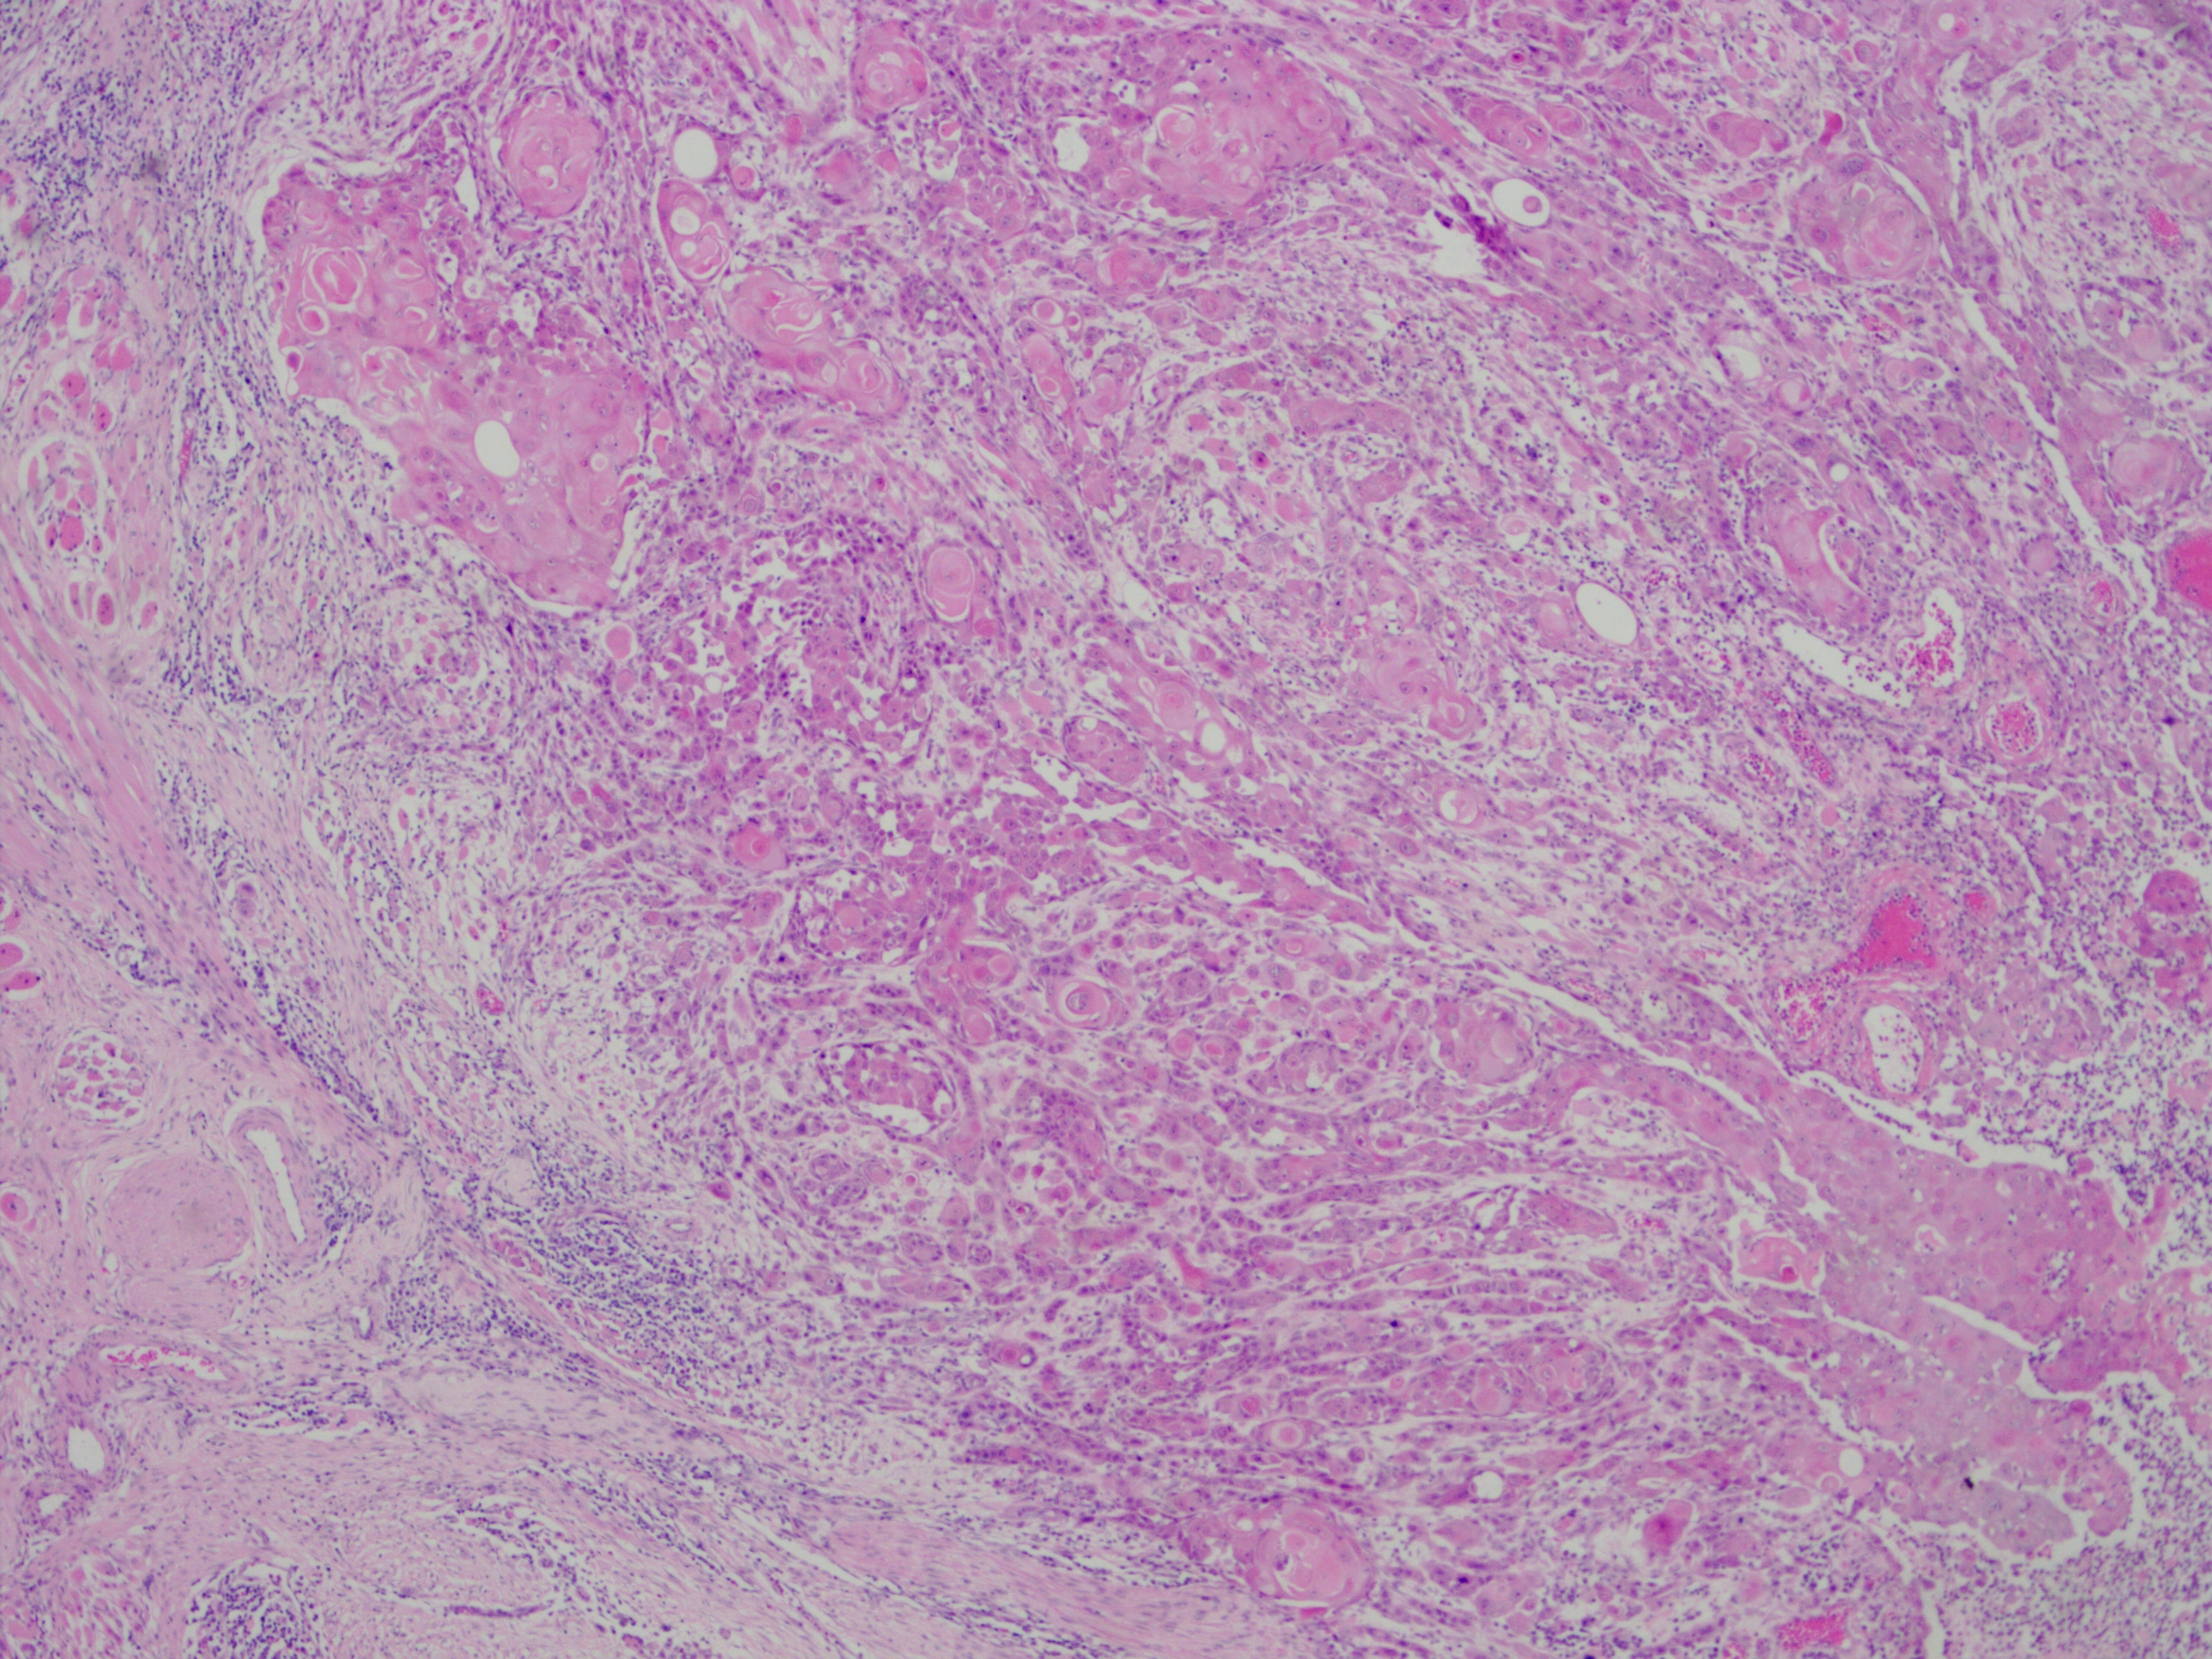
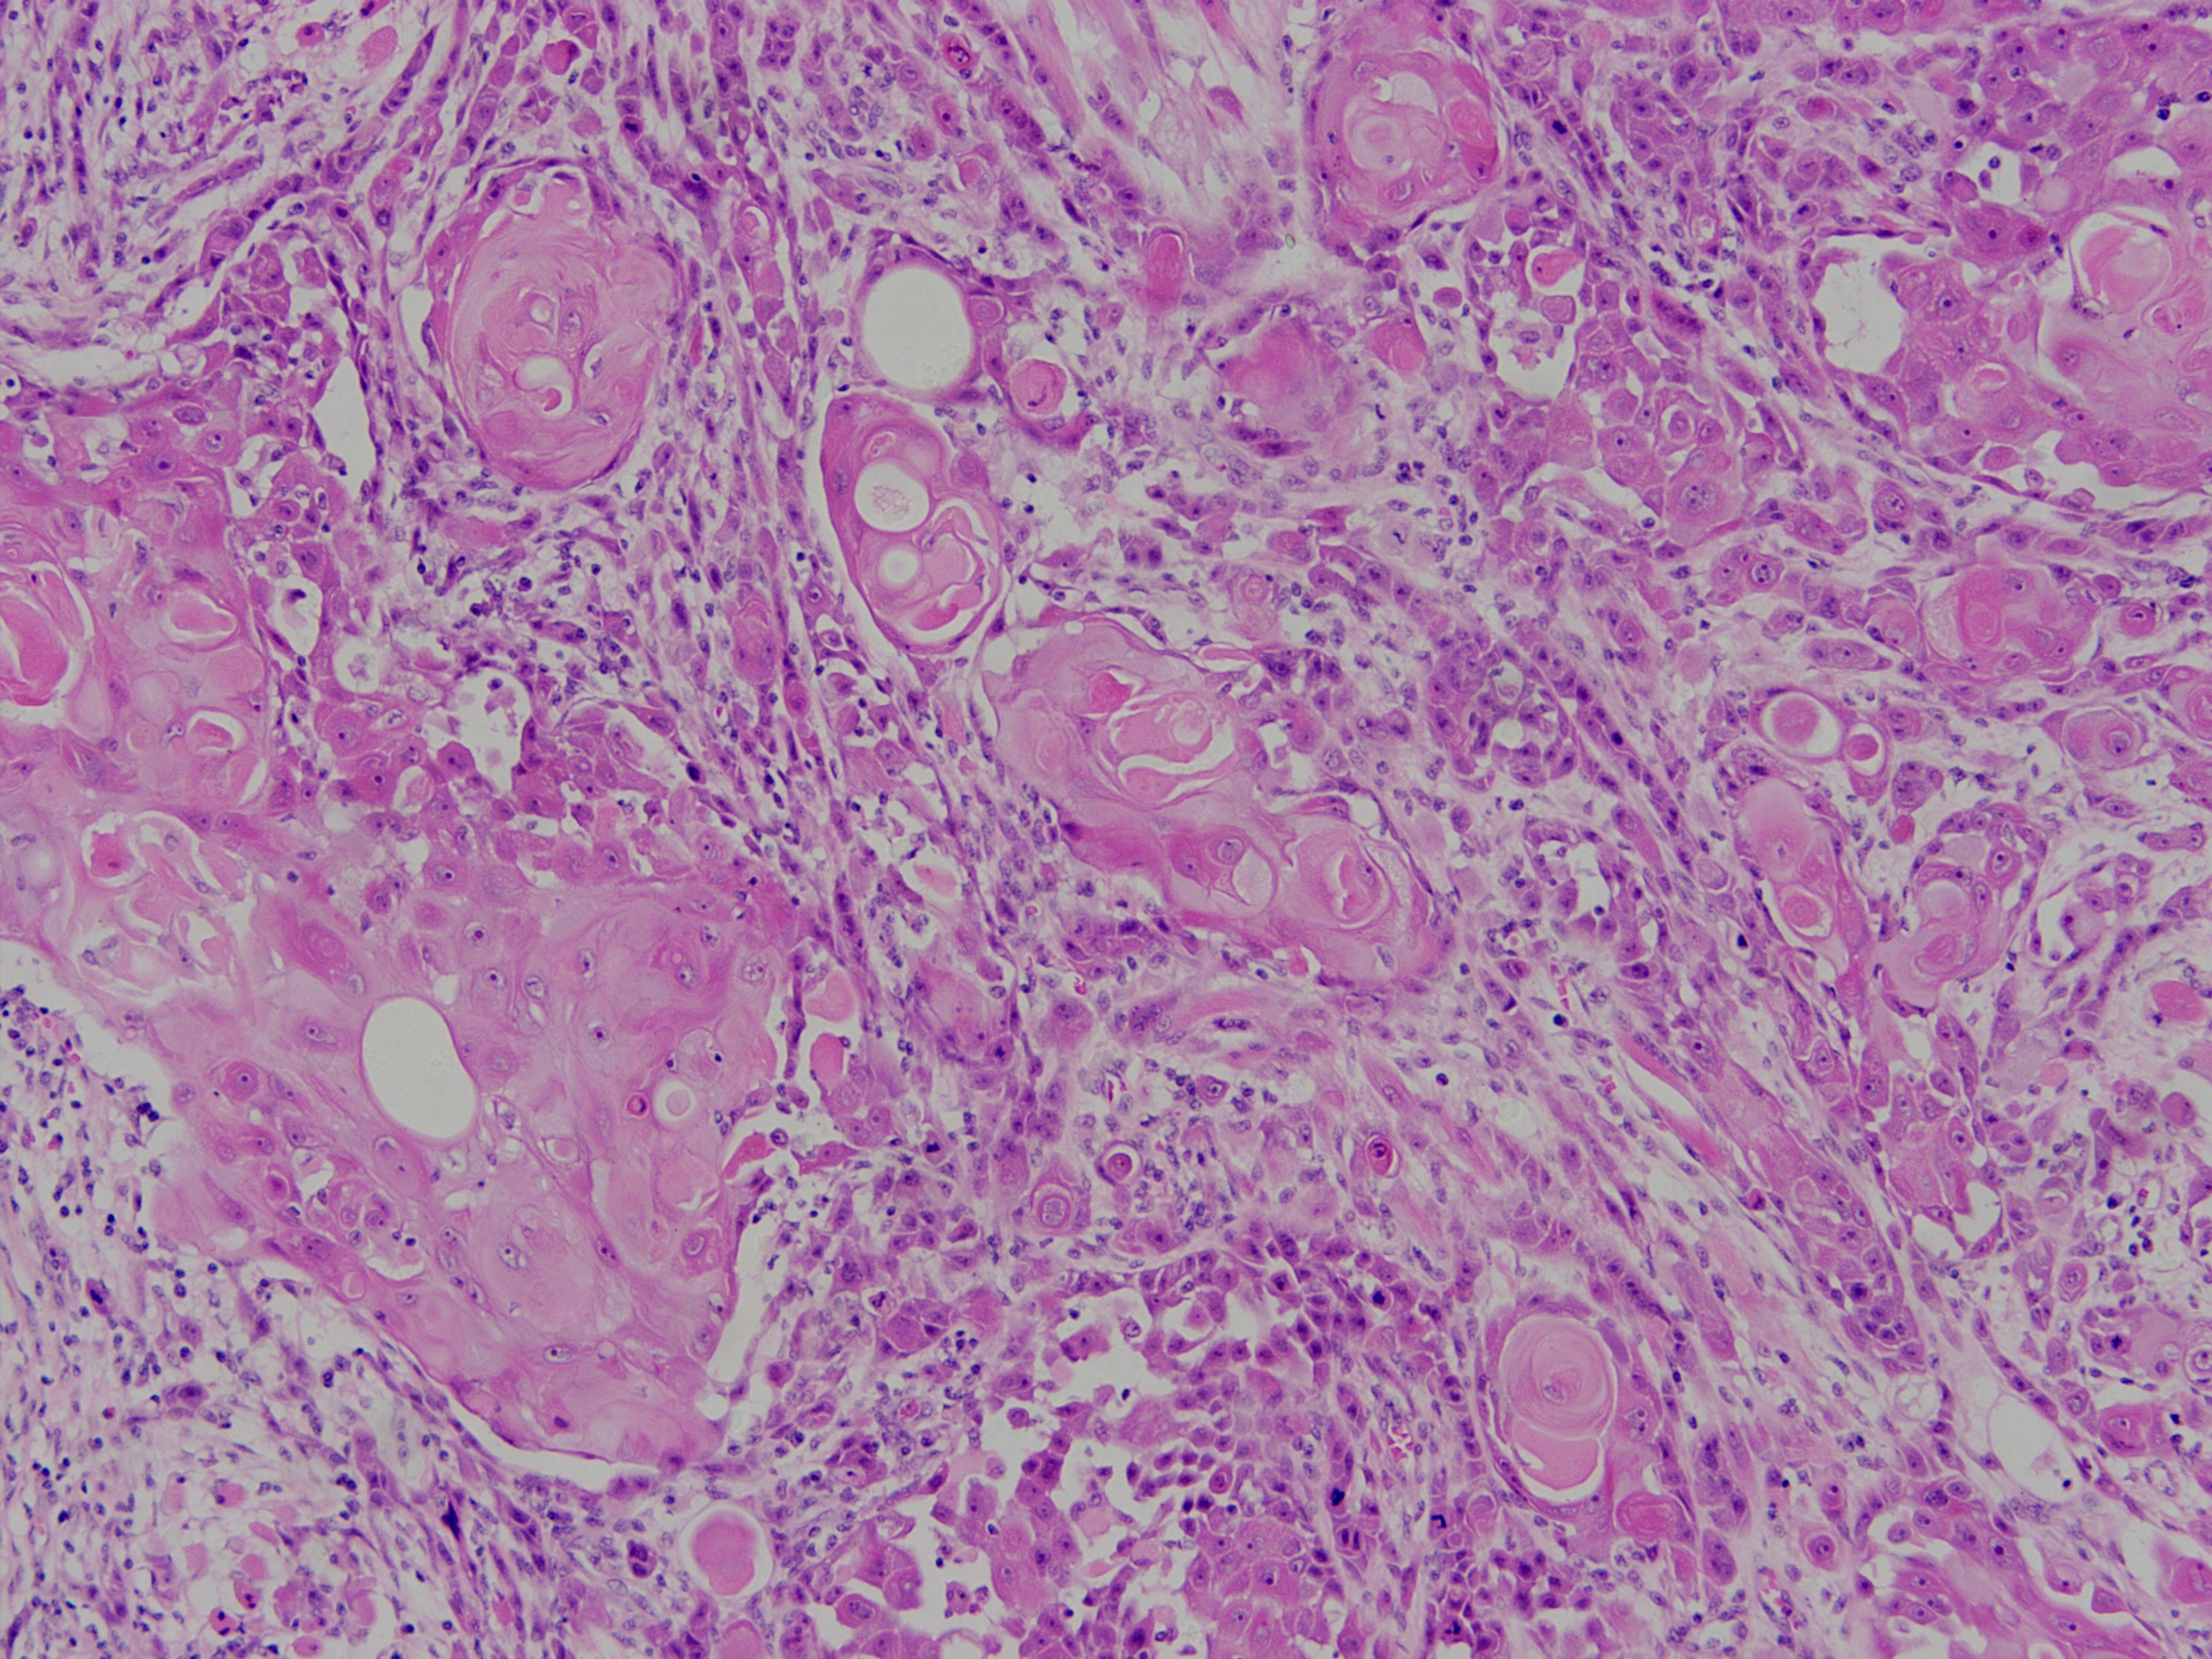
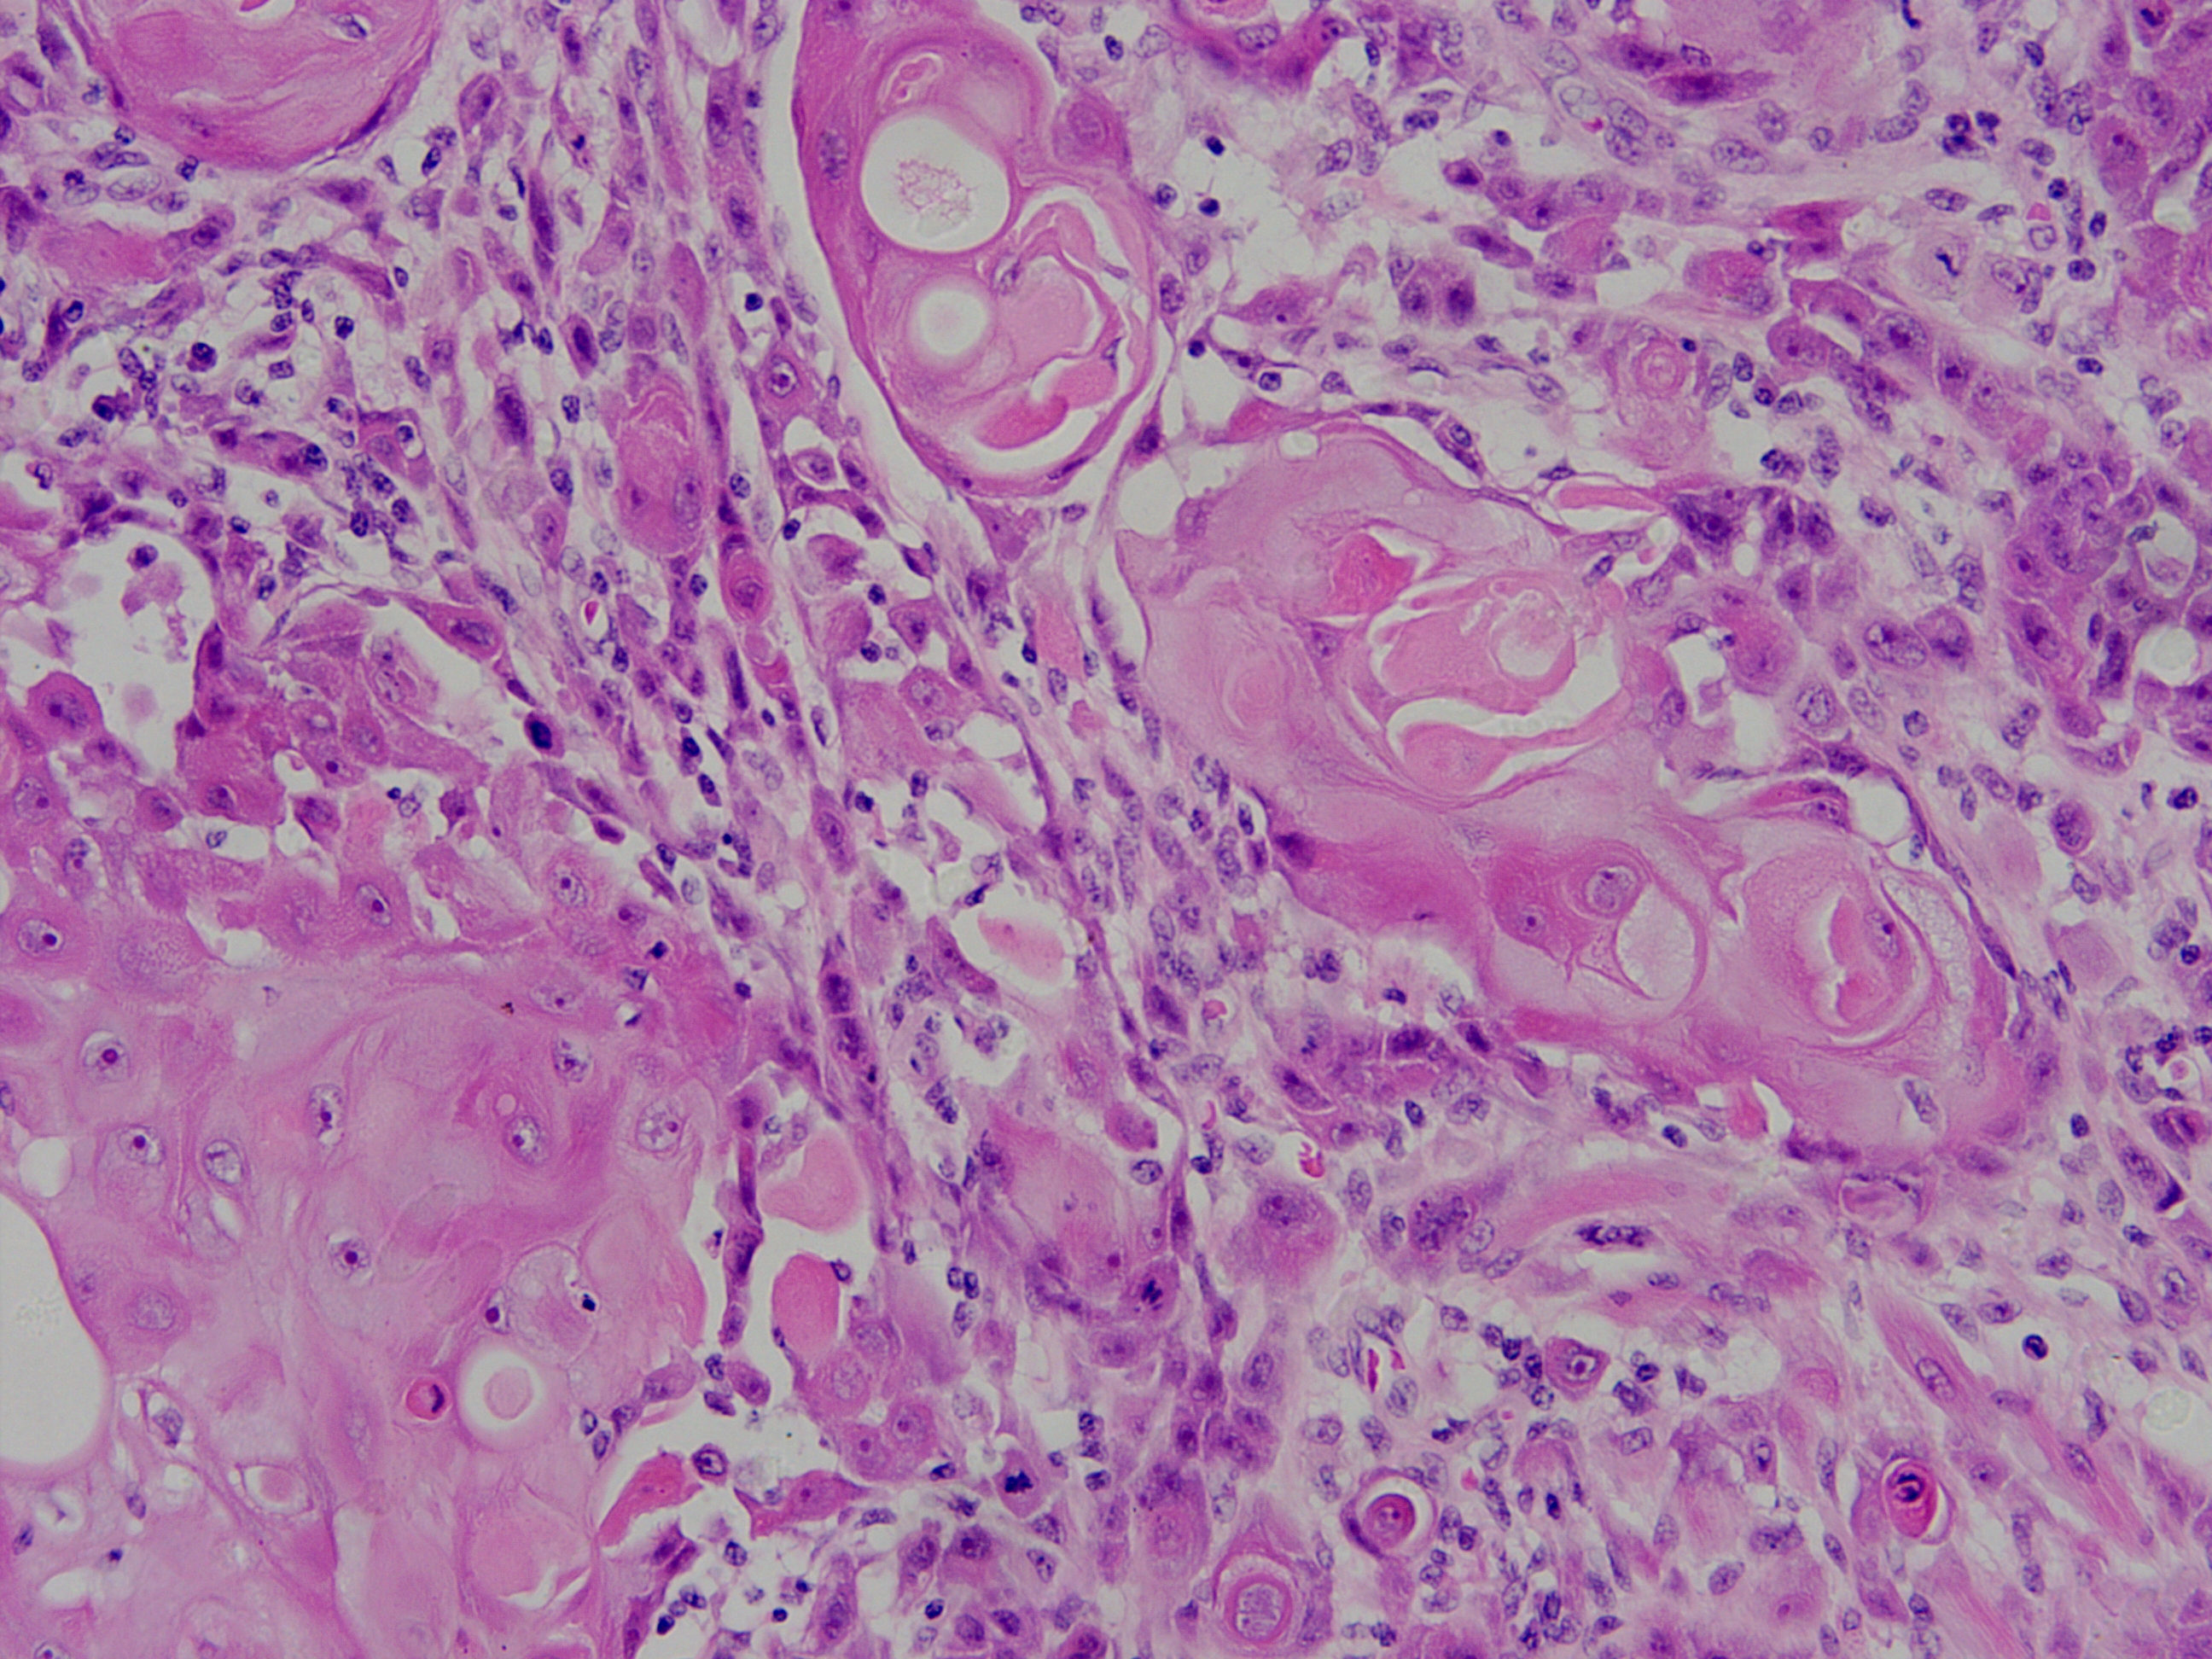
Hematoxylin and eosin section from the tongue, with the tumor core photographed through the microscope with objectives of 4×, 10× and 20×, in that order.
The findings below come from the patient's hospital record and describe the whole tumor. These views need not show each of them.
The tumor was diagnosed as well differentiated oral squamous cell carcinoma. The record also documents vascular invasion and lymph node metastasis. The record shows no perineural invasion. The resection margin was recorded as negative.